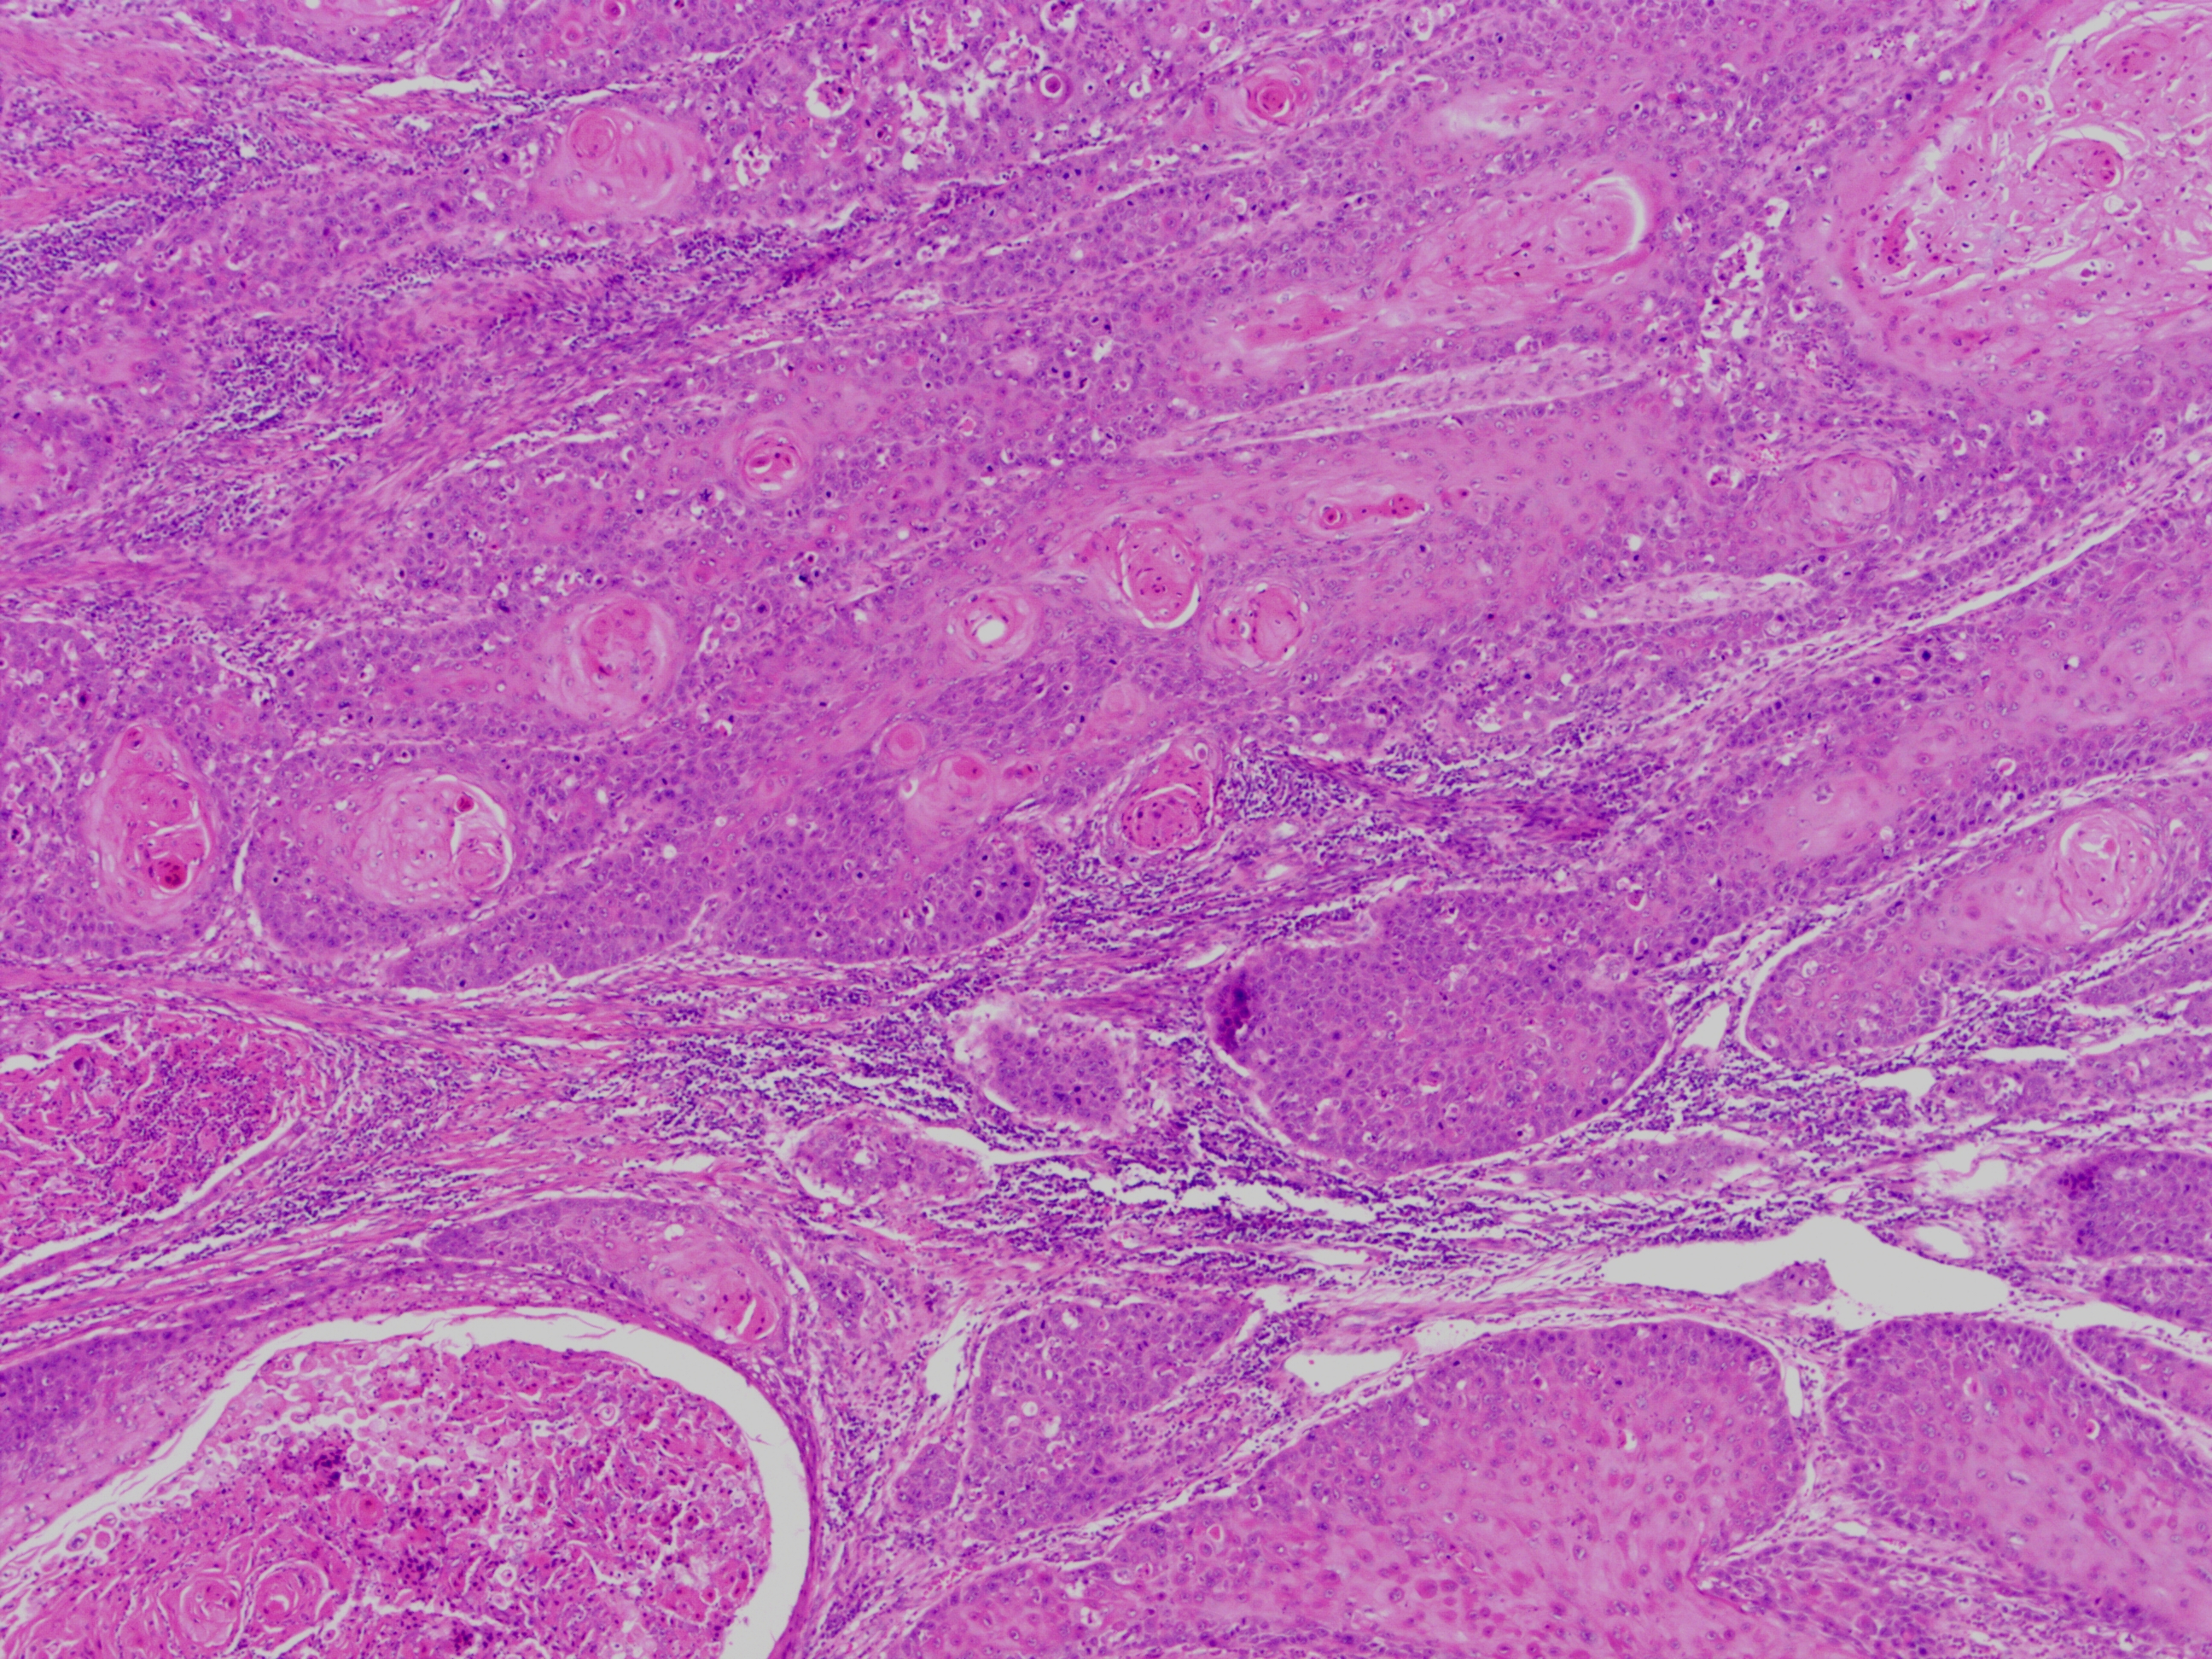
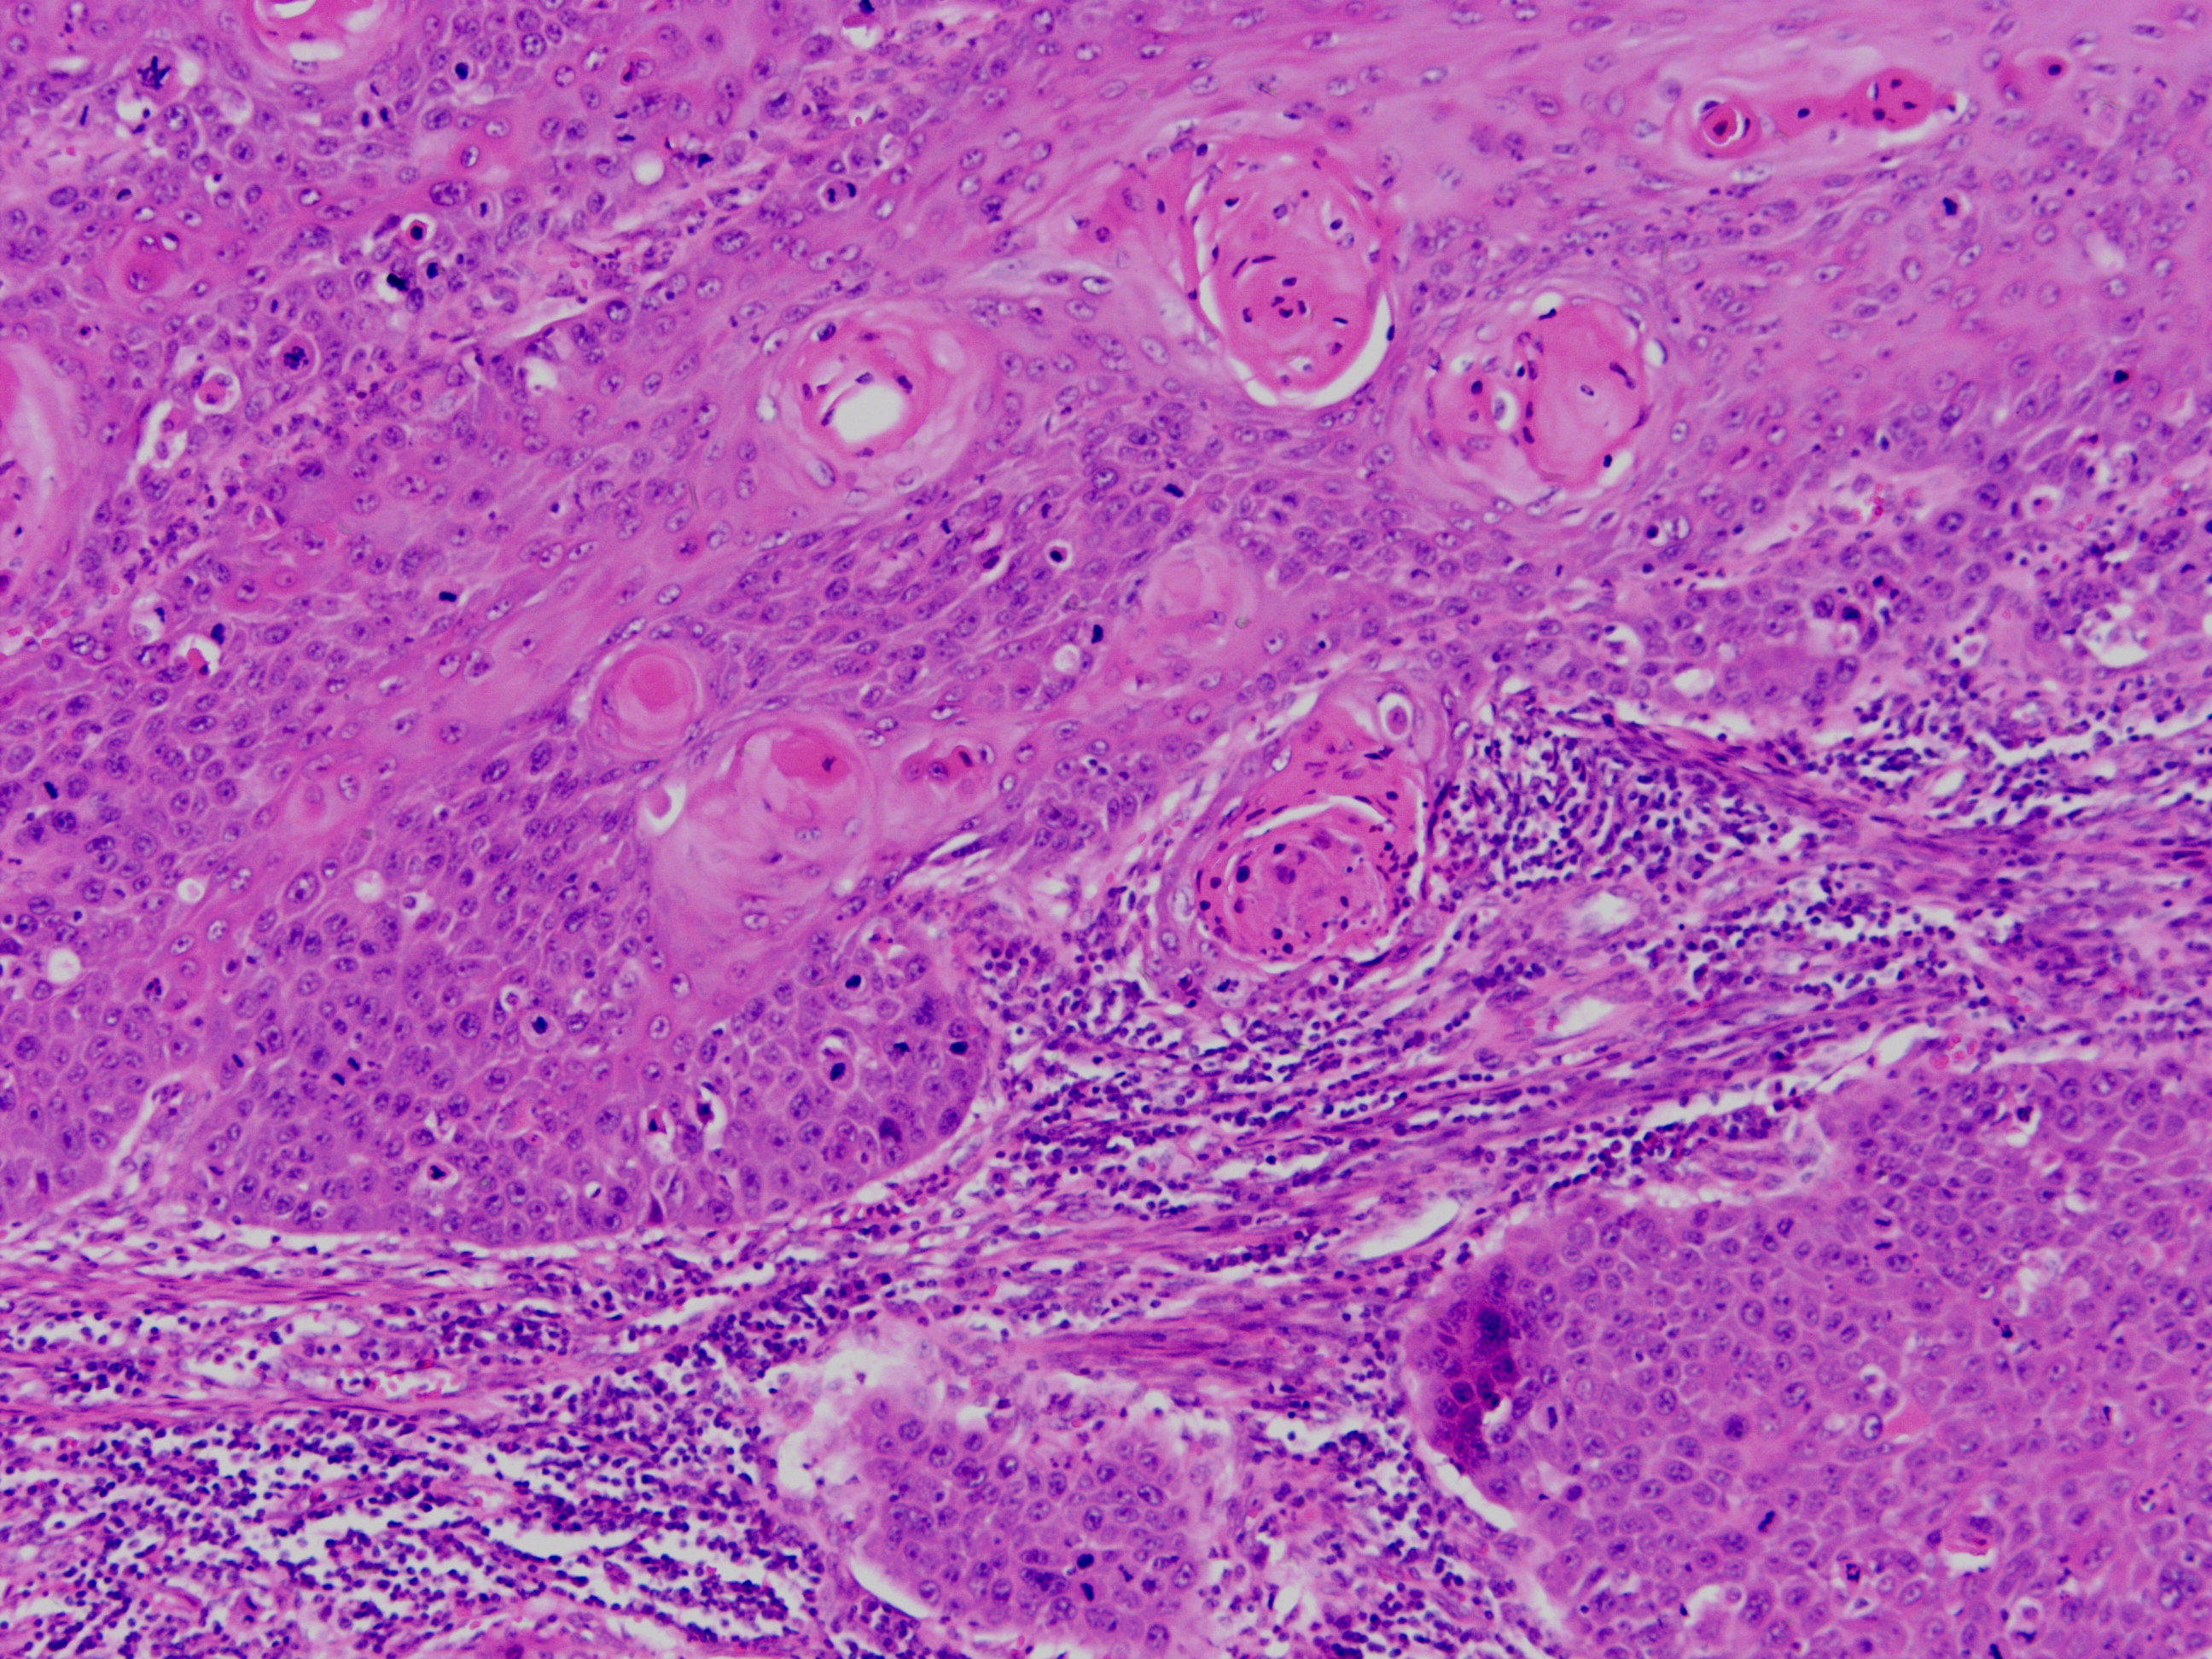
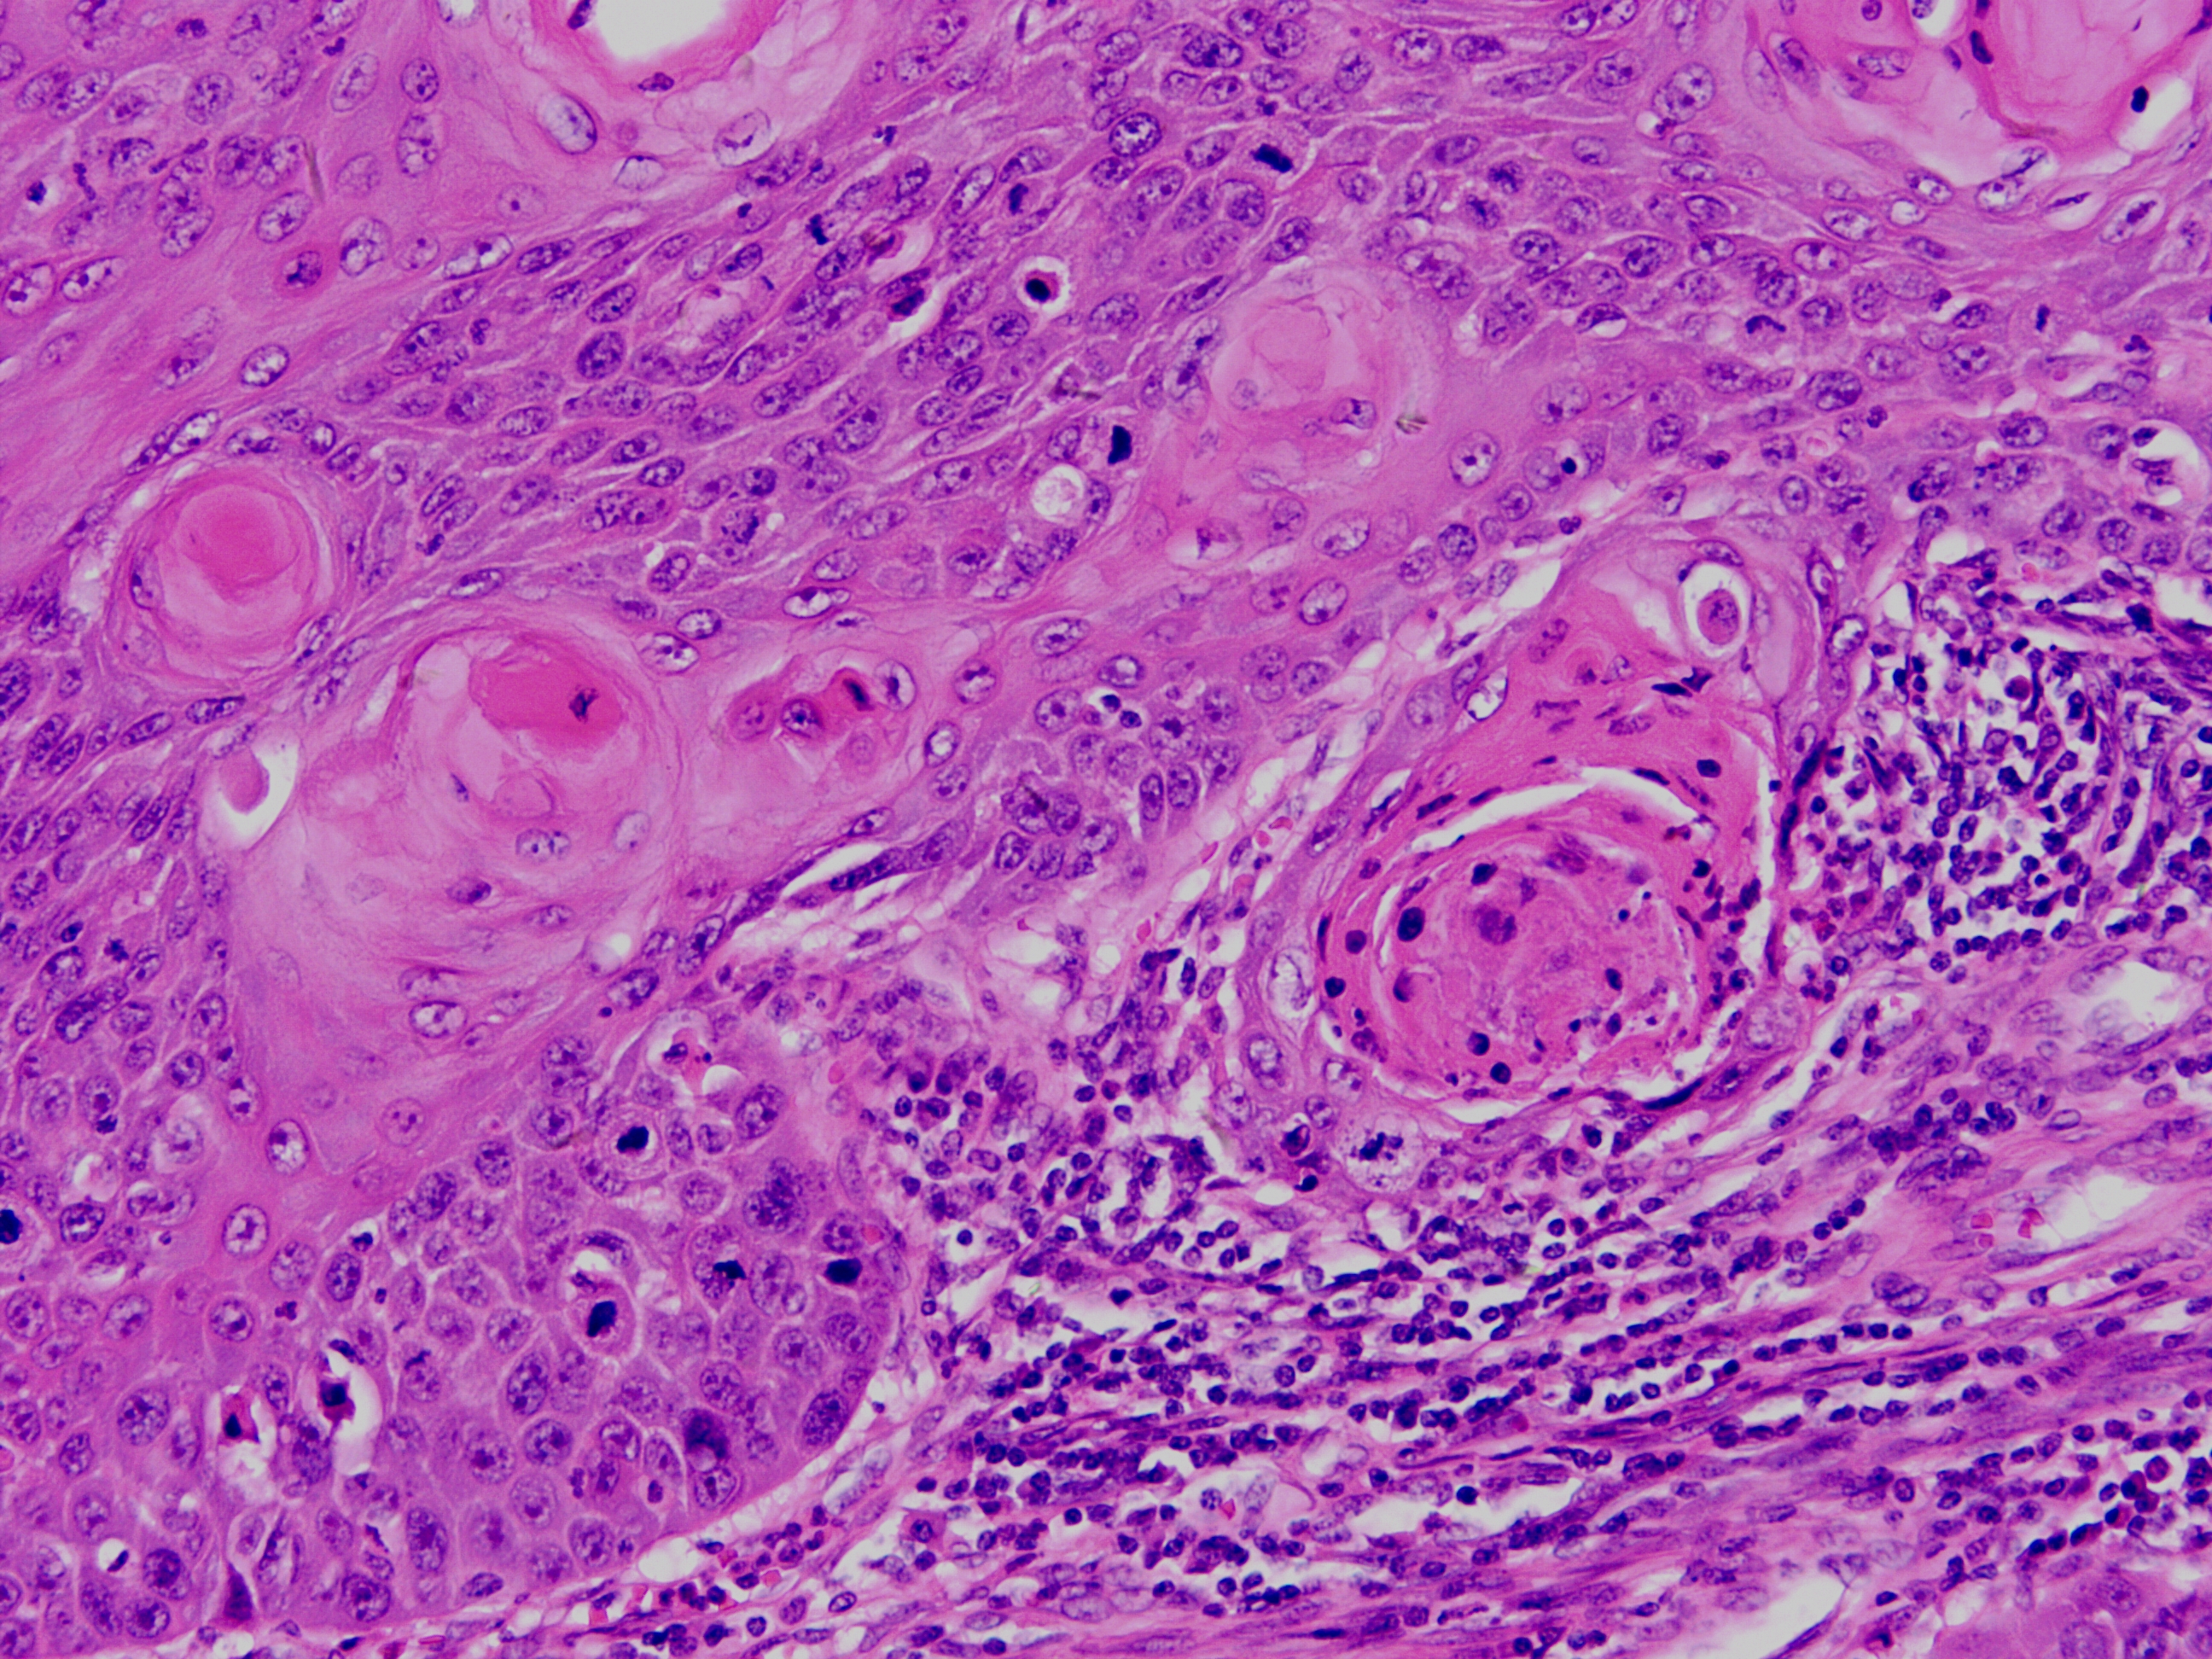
H&E section from the gingiva or jaw showing the core of the tumor with objectives of 4×, 10× and 20×, in that order.
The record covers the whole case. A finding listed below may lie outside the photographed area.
The tumor was diagnosed as well differentiated squamous cell carcinoma of the gingiva or jaw. The record does not list perineural invasion (PNI), intravascular tumor emboli or lymph node metastasis. The record gives the resection margin as clear of tumor.